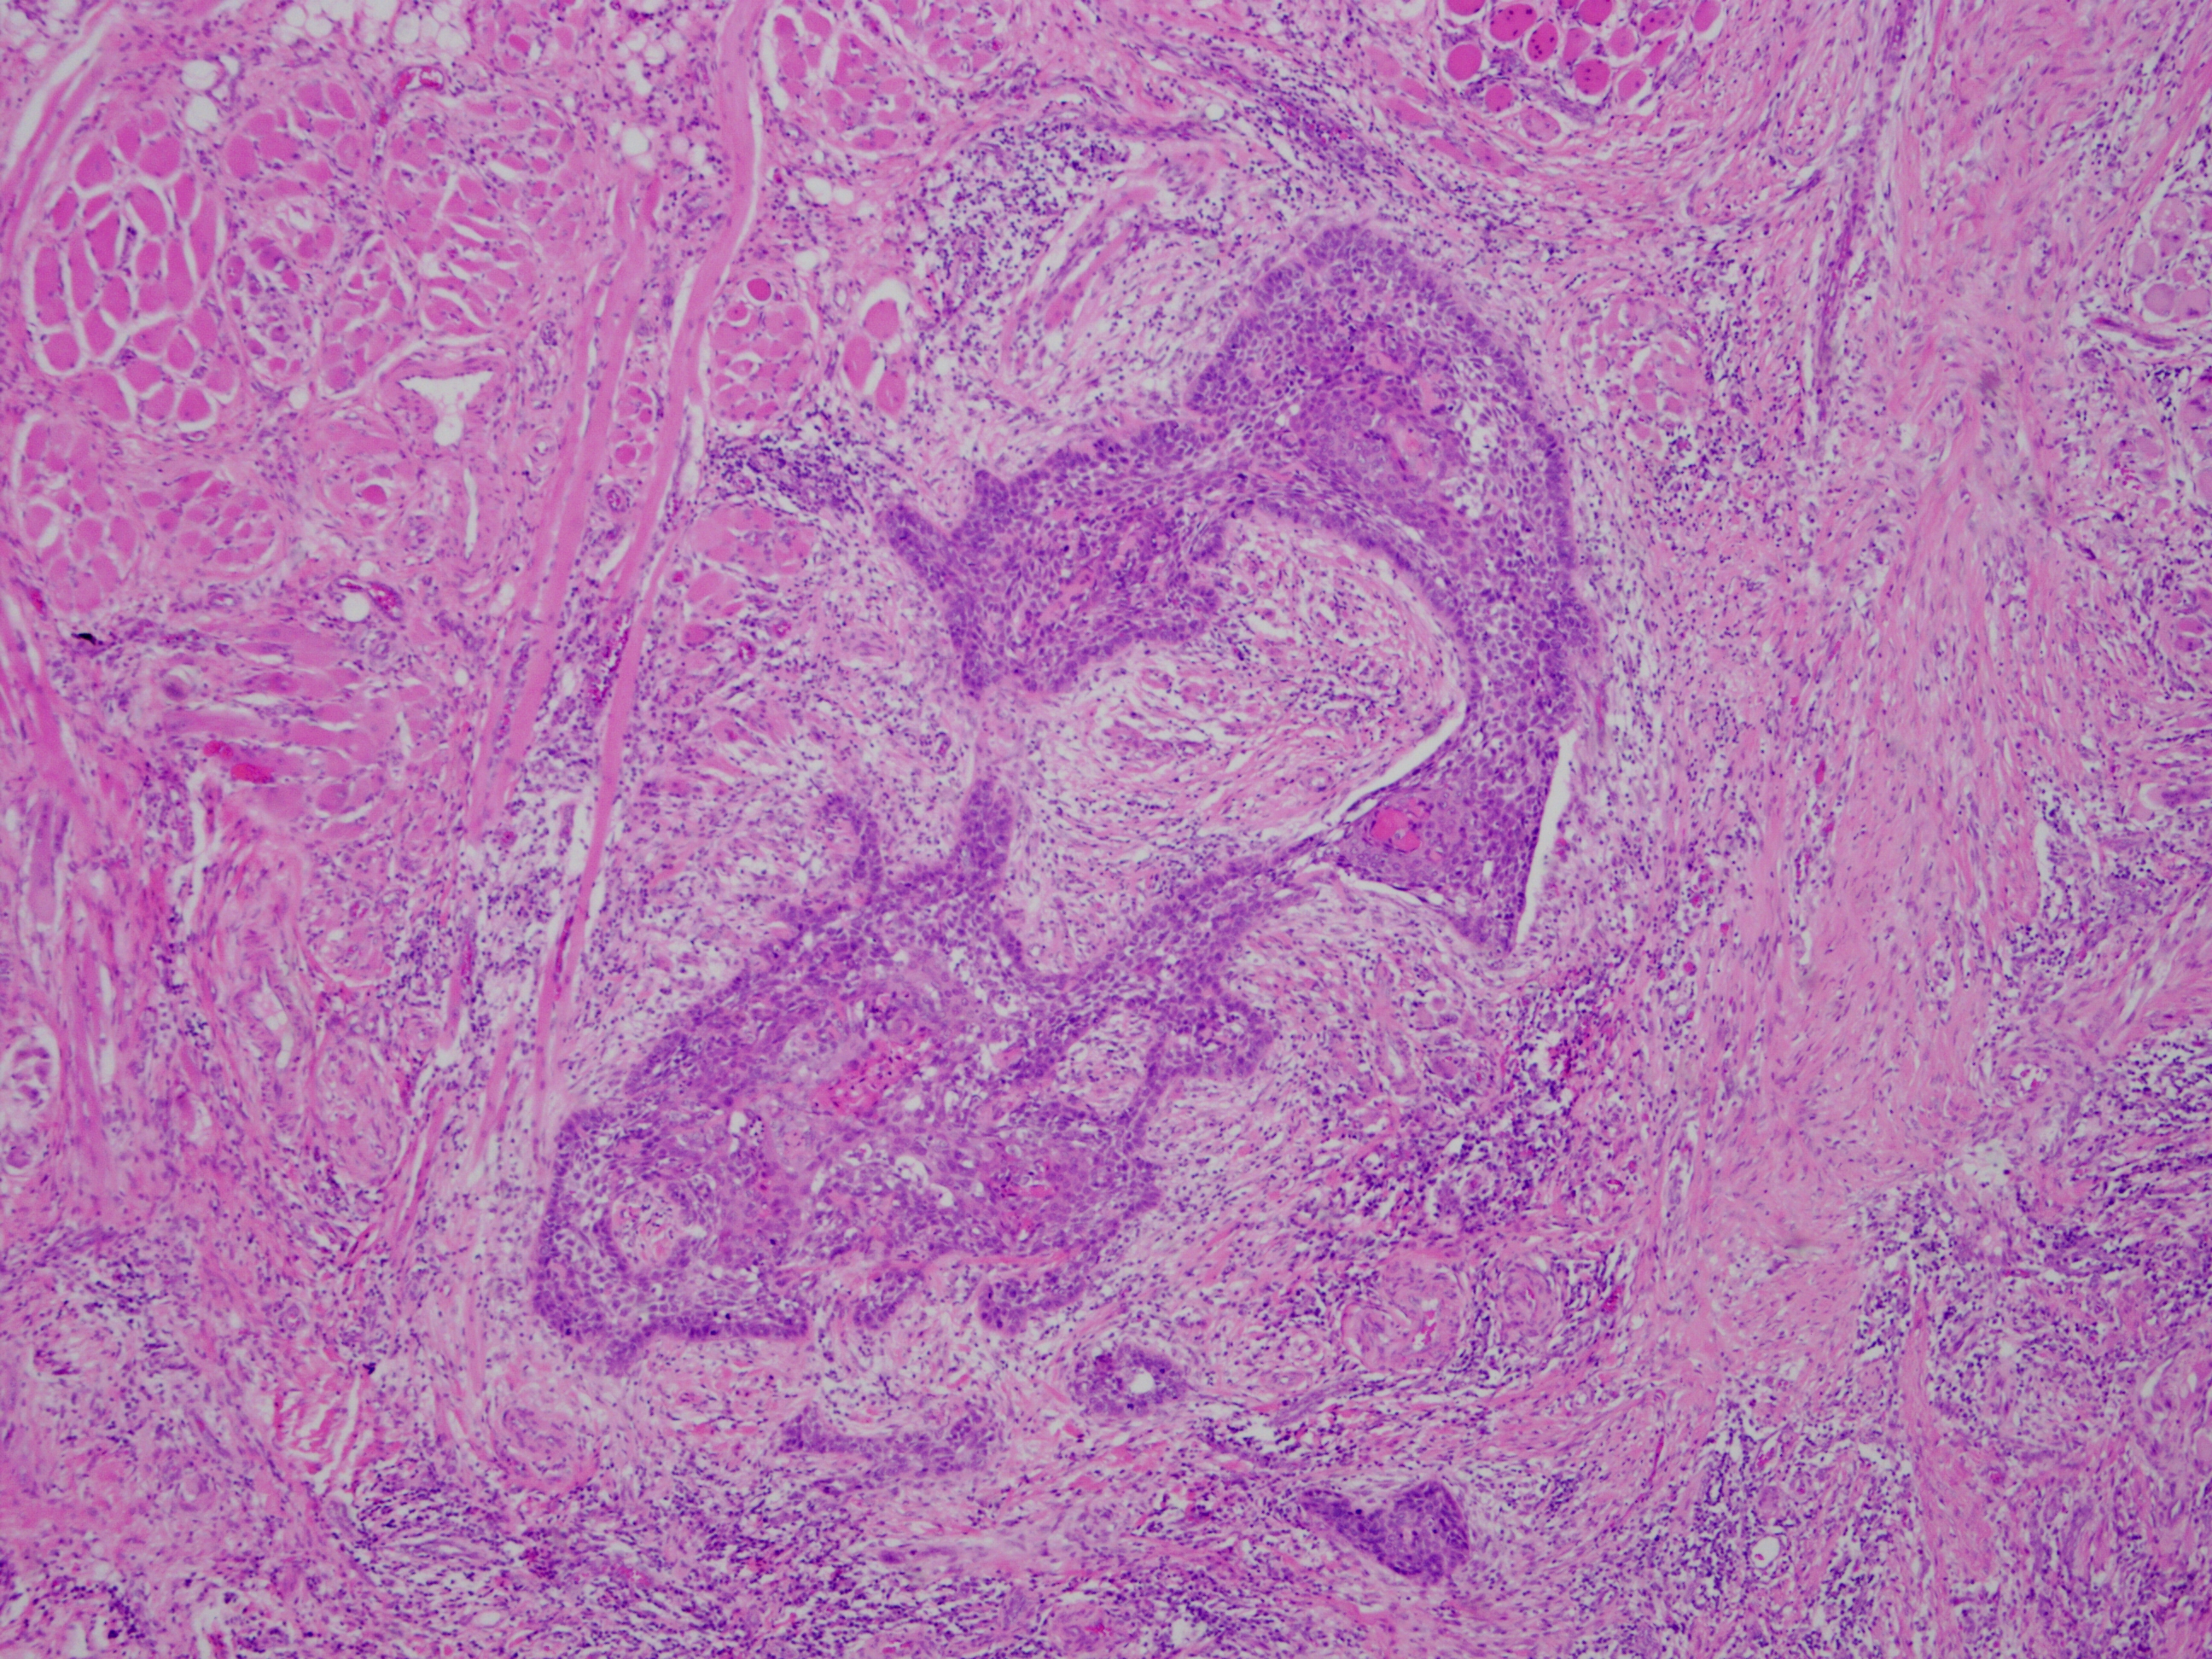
Image 1: H&E stain, original magnification ×40.
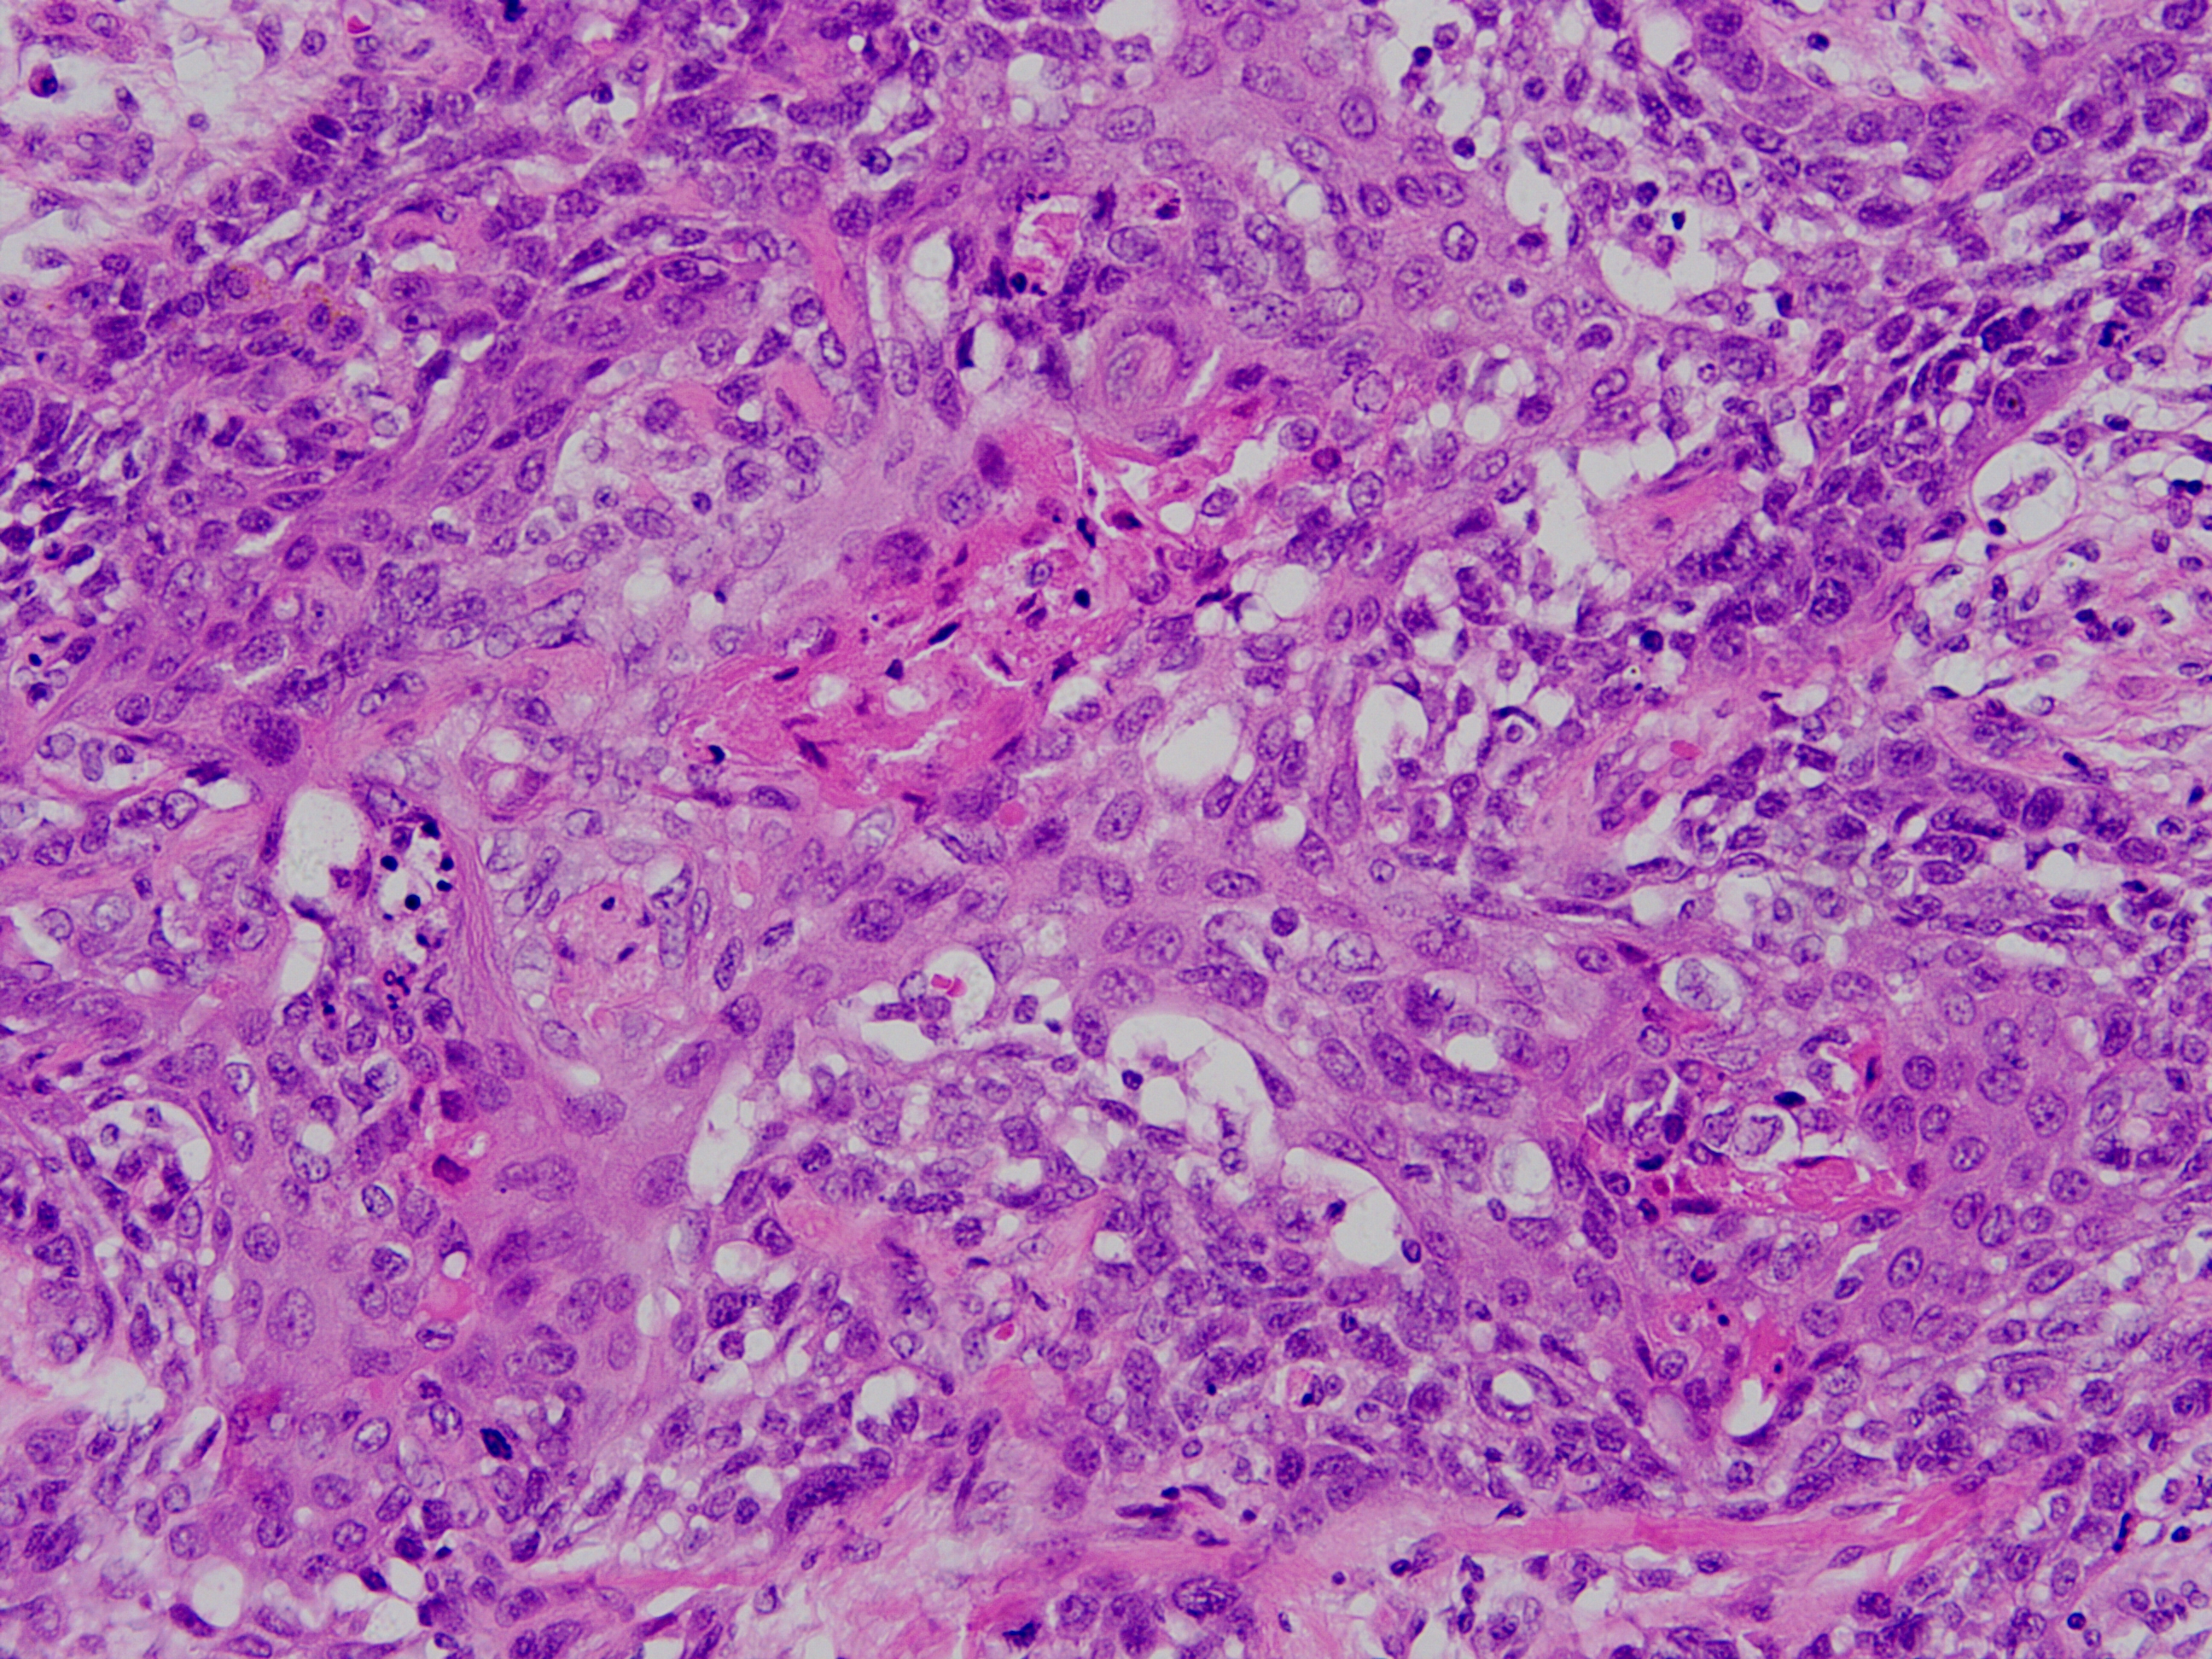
Image 2: H&E stain, original magnification ×200.
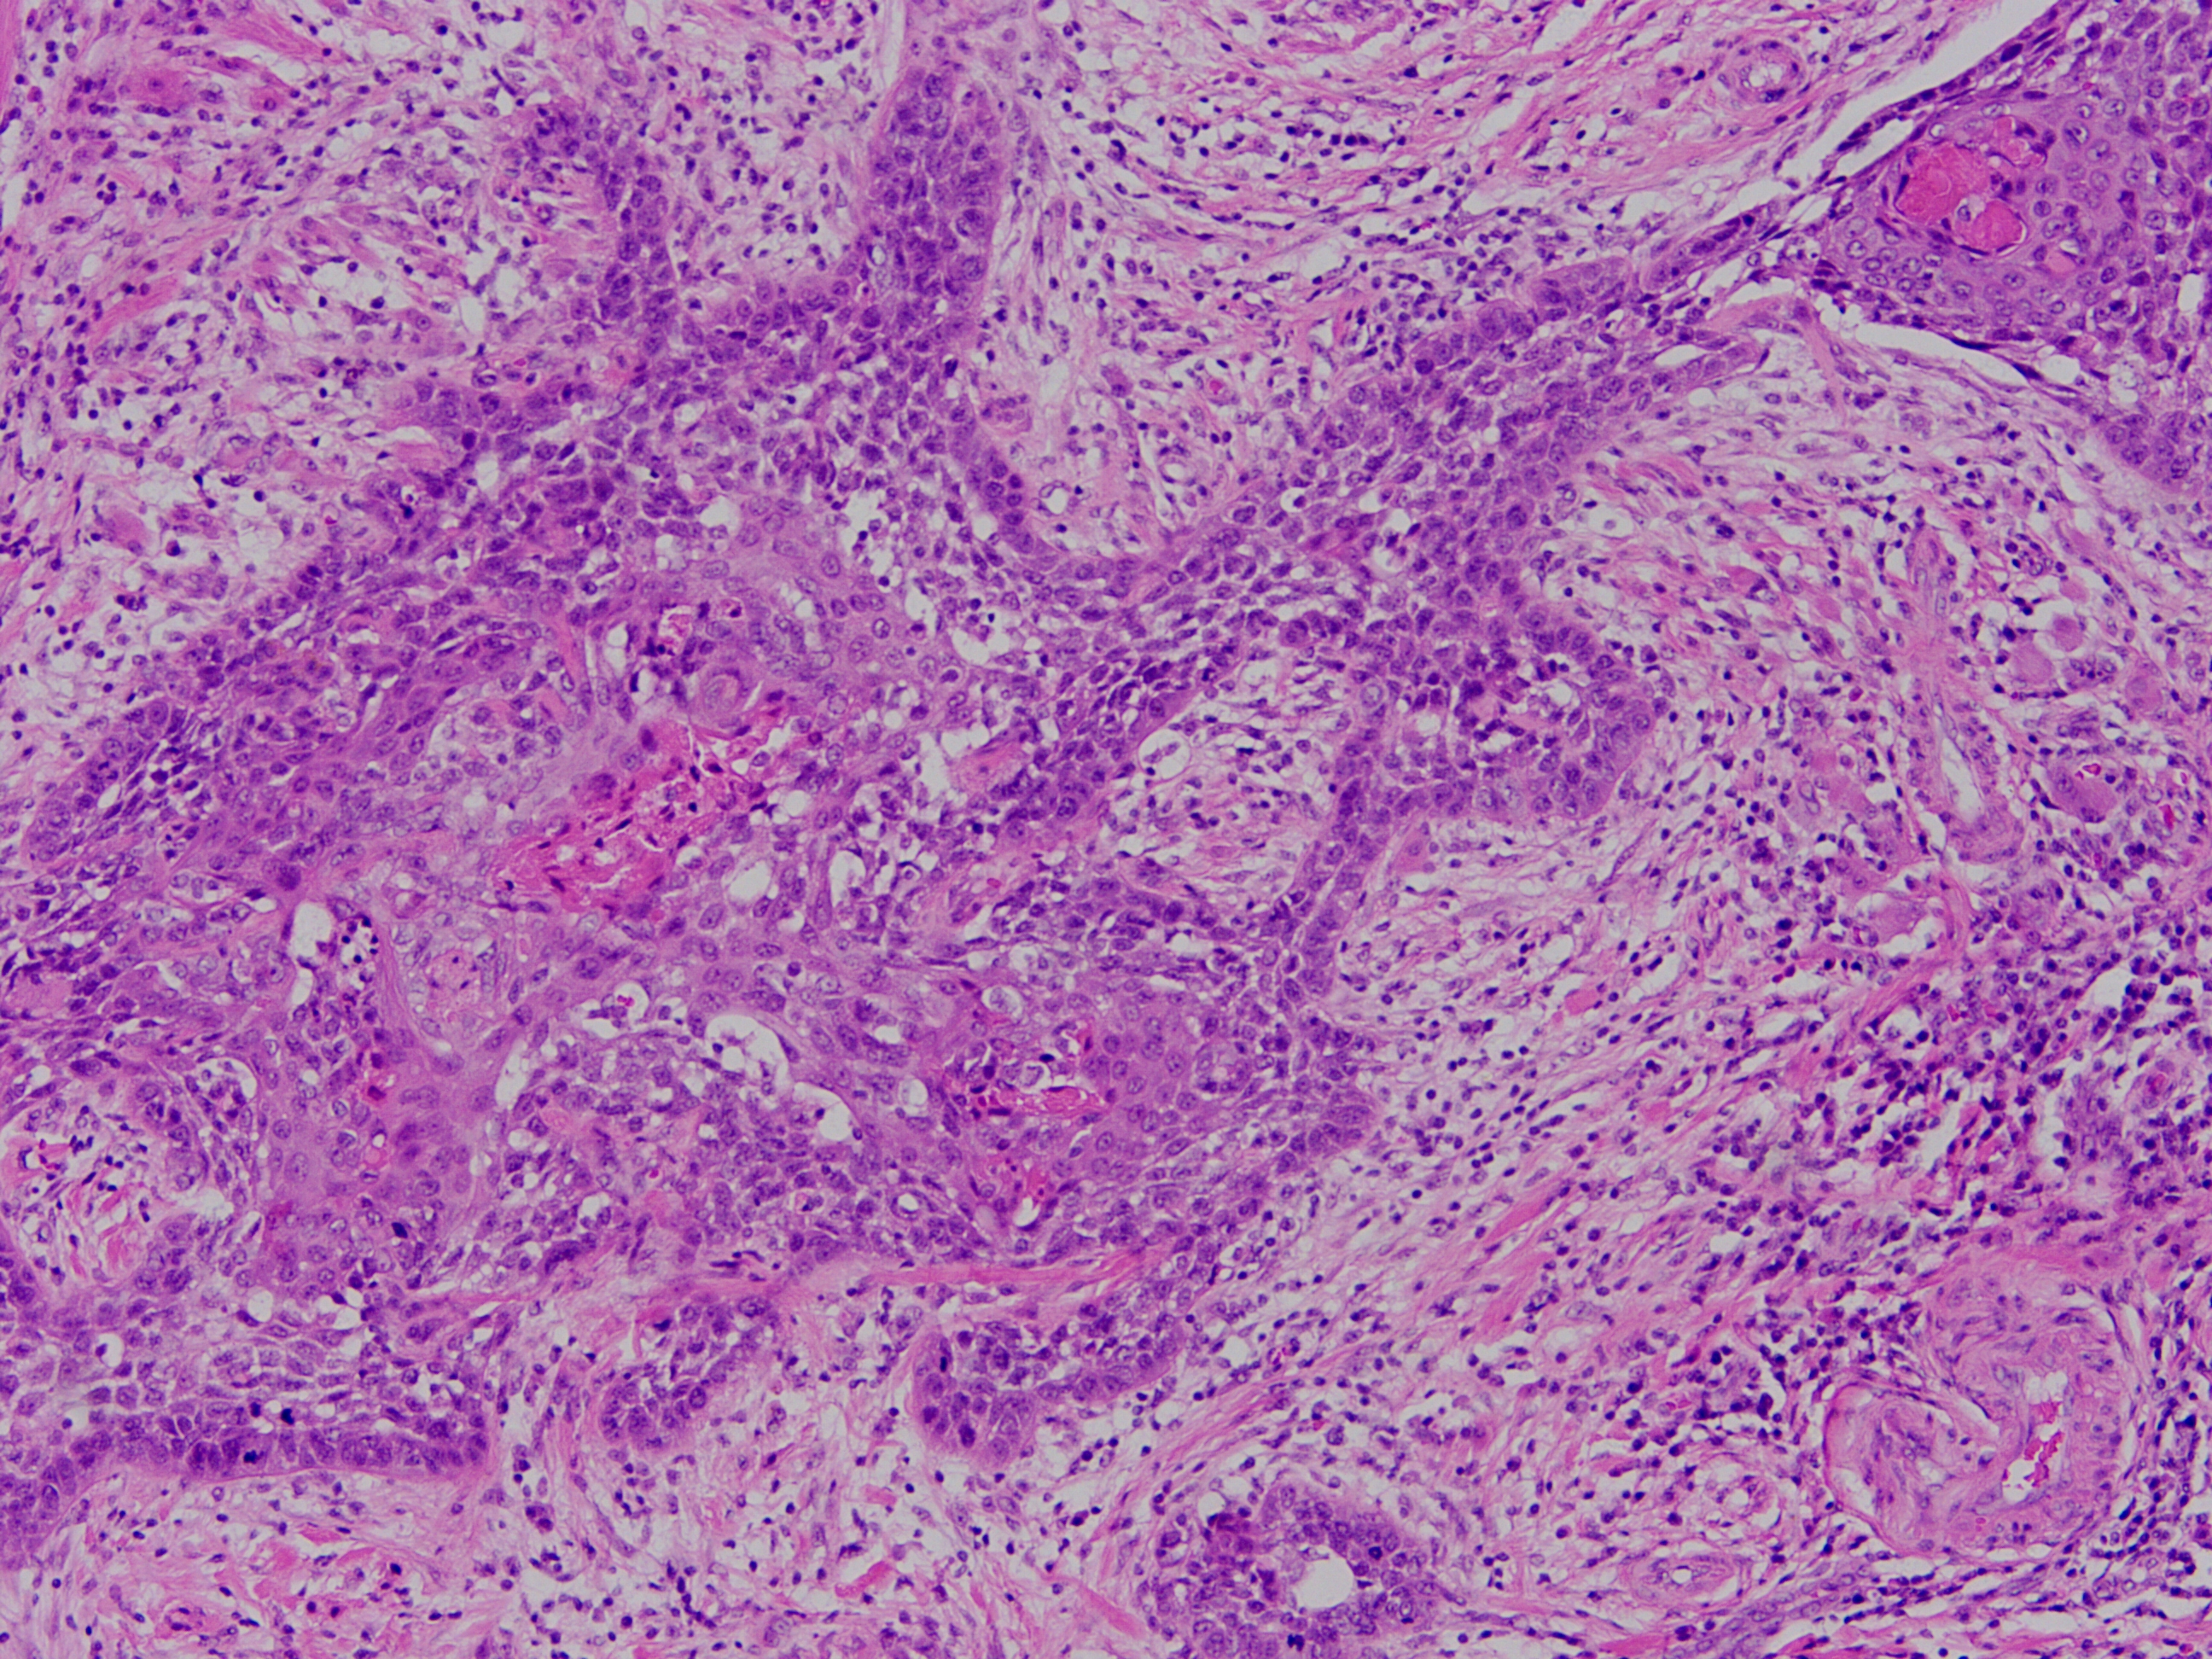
Image 3: H&E stain, original magnification ×100.
Hematoxylin and eosin section from the tongue, with the central part of the tumor photographed through the microscope.
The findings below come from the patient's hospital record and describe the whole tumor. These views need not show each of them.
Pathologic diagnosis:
Oral squamous cell carcinoma, moderately differentiated.
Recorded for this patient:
There is no record of perineural invasion (PNI), vascular invasion or lymph node metastasis. The resection margin was recorded as clear of tumor.